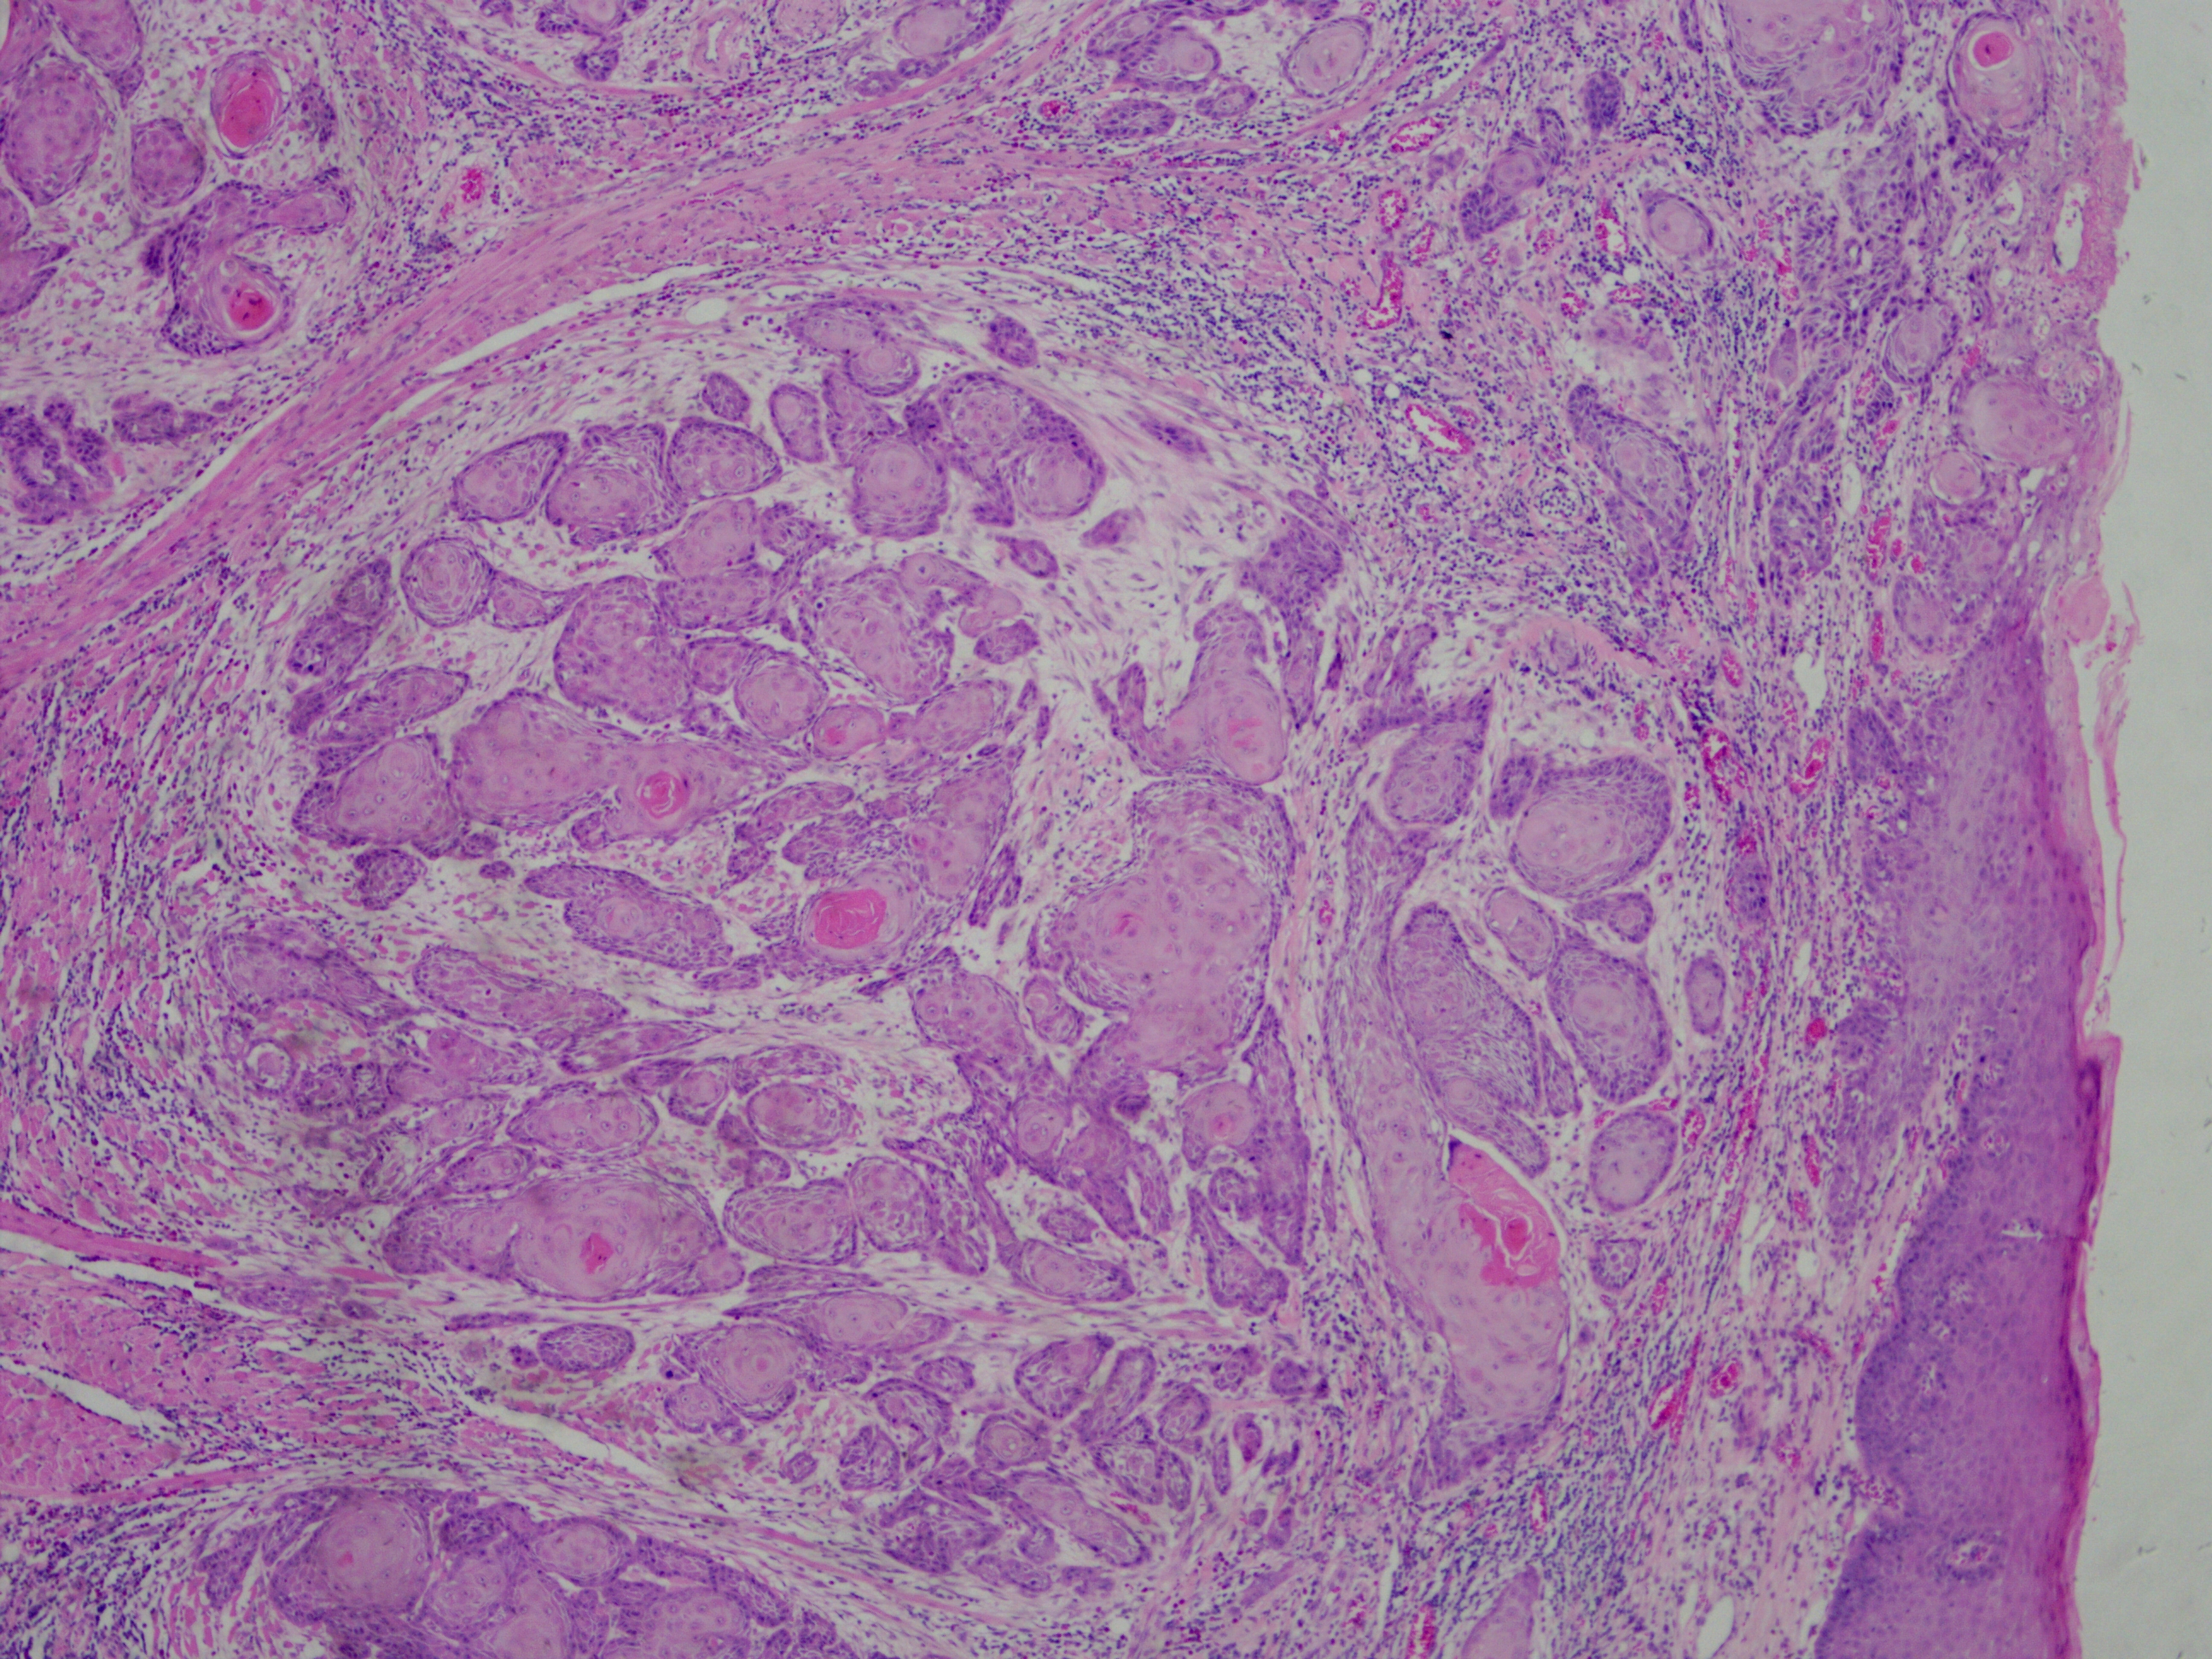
Image 1: H&E stain, total magnification 40×.
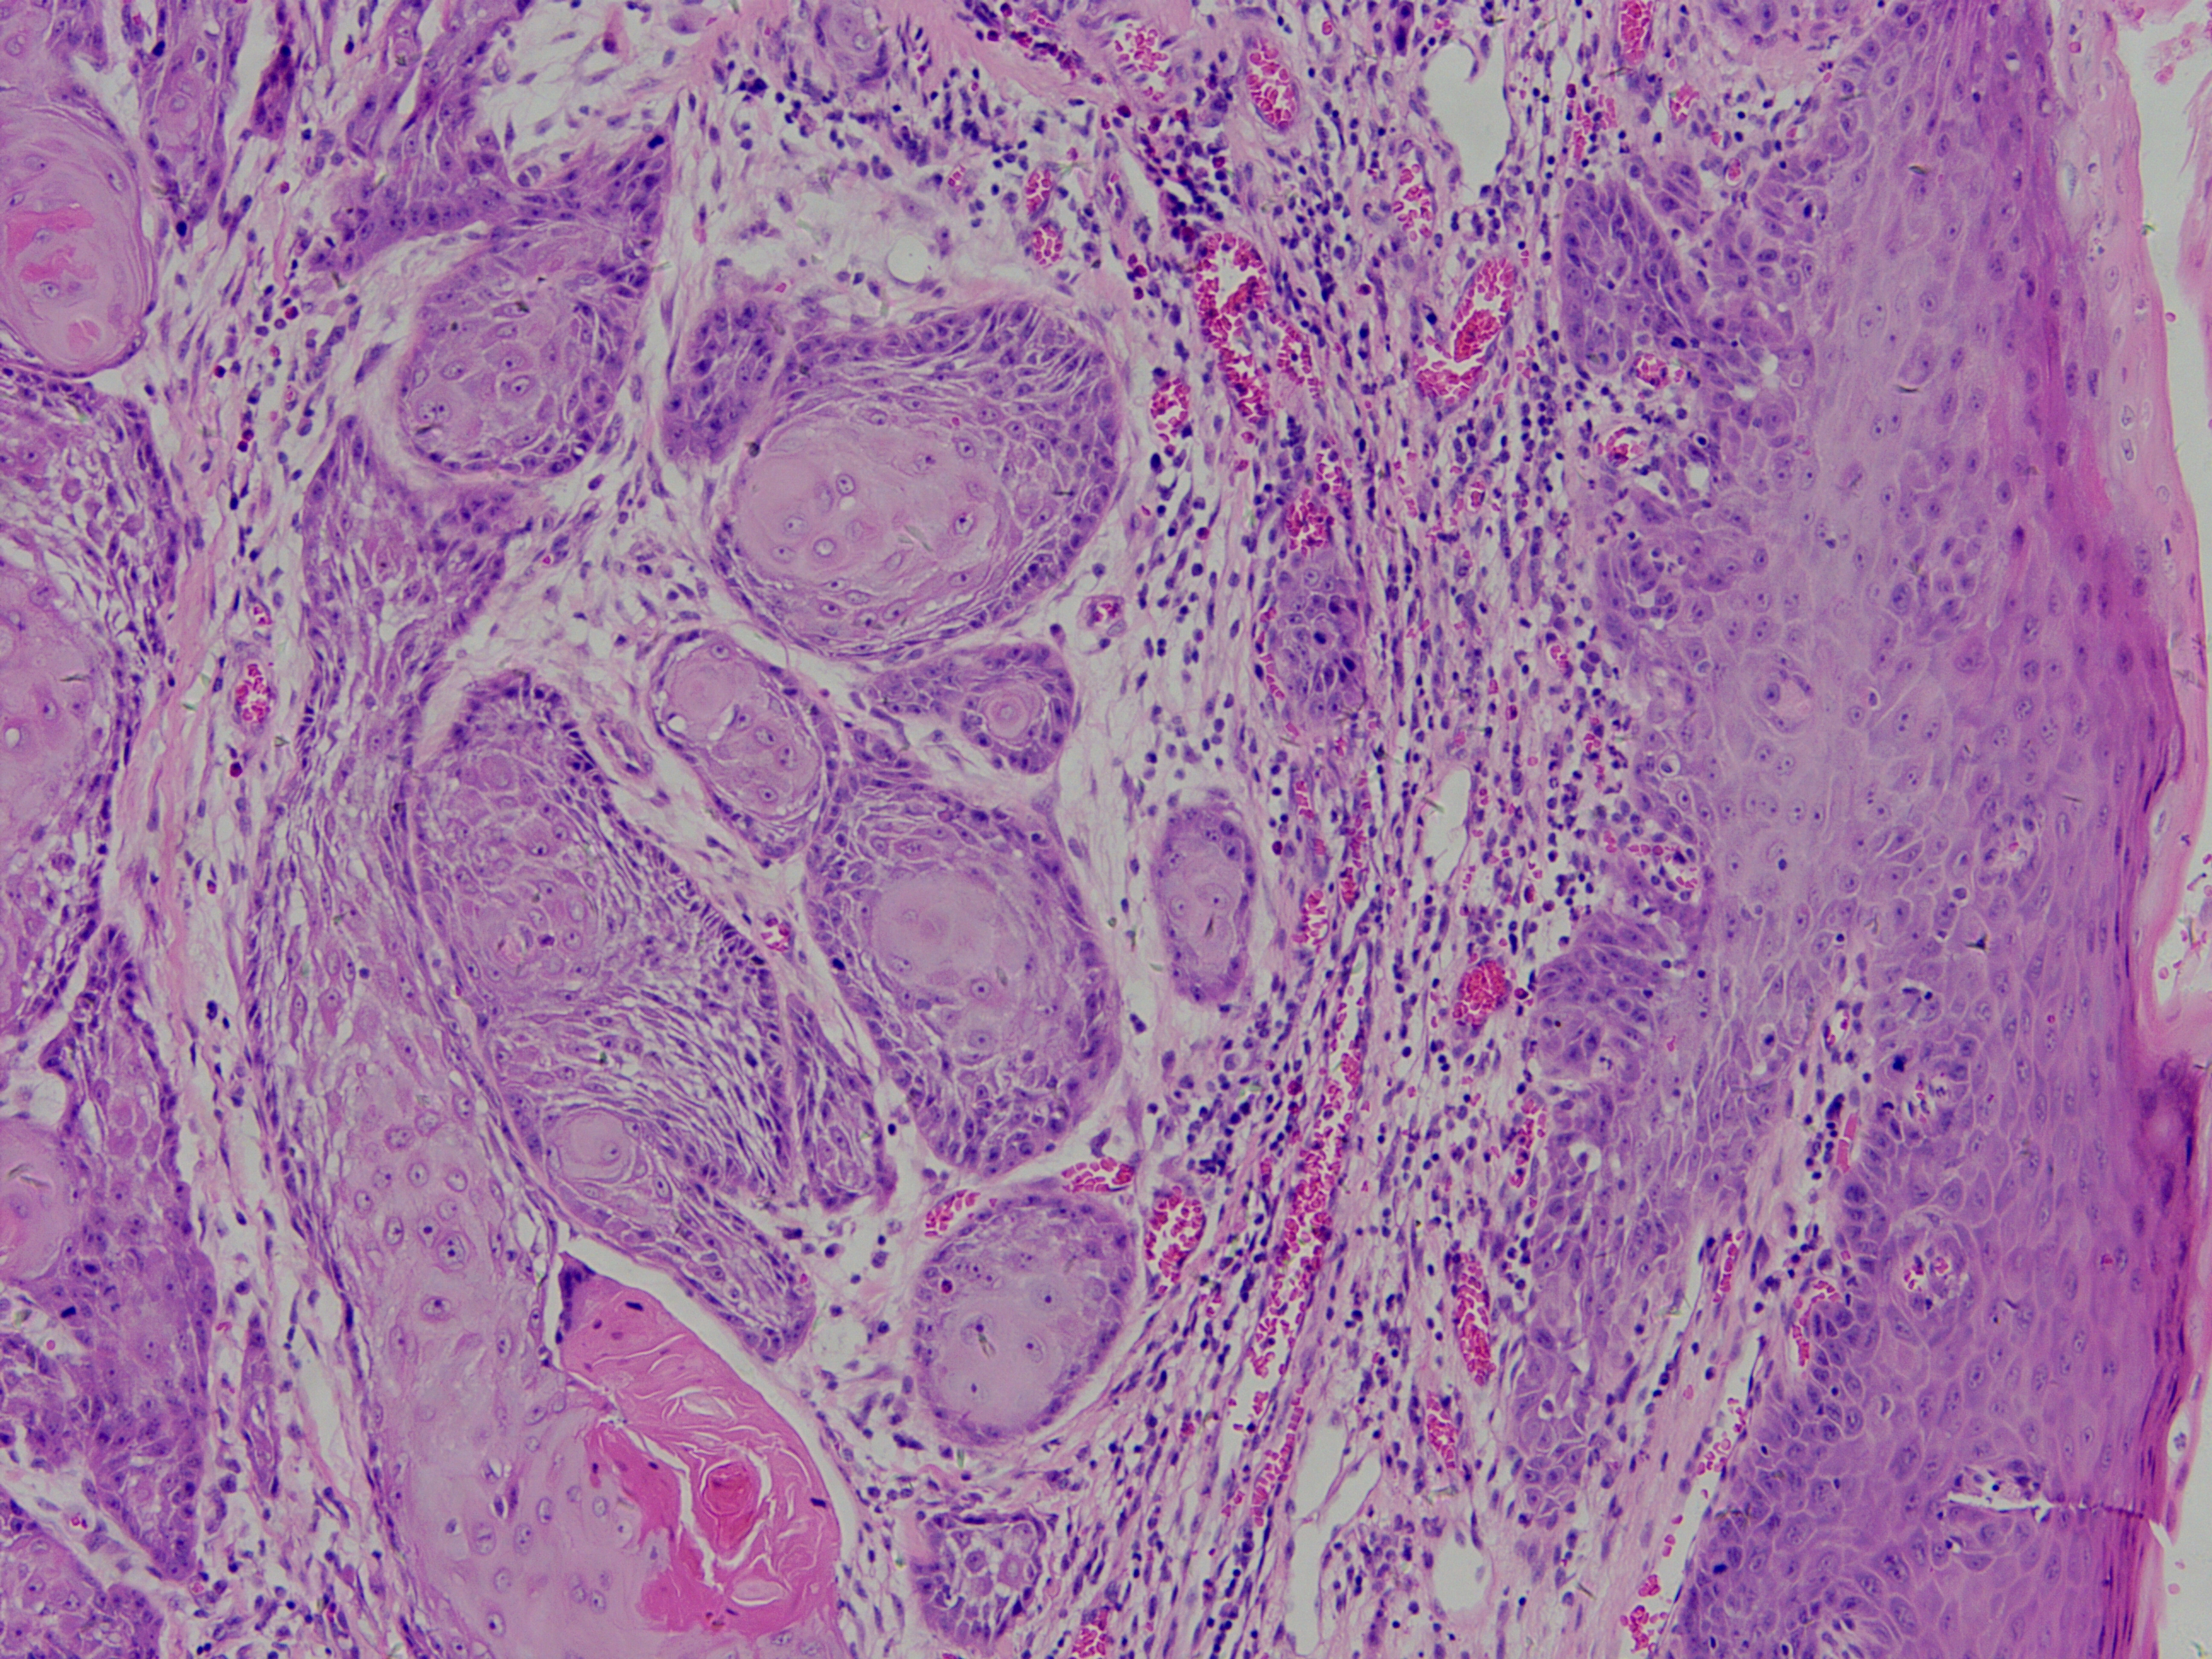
Image 2: H&E stain, total magnification 100×.
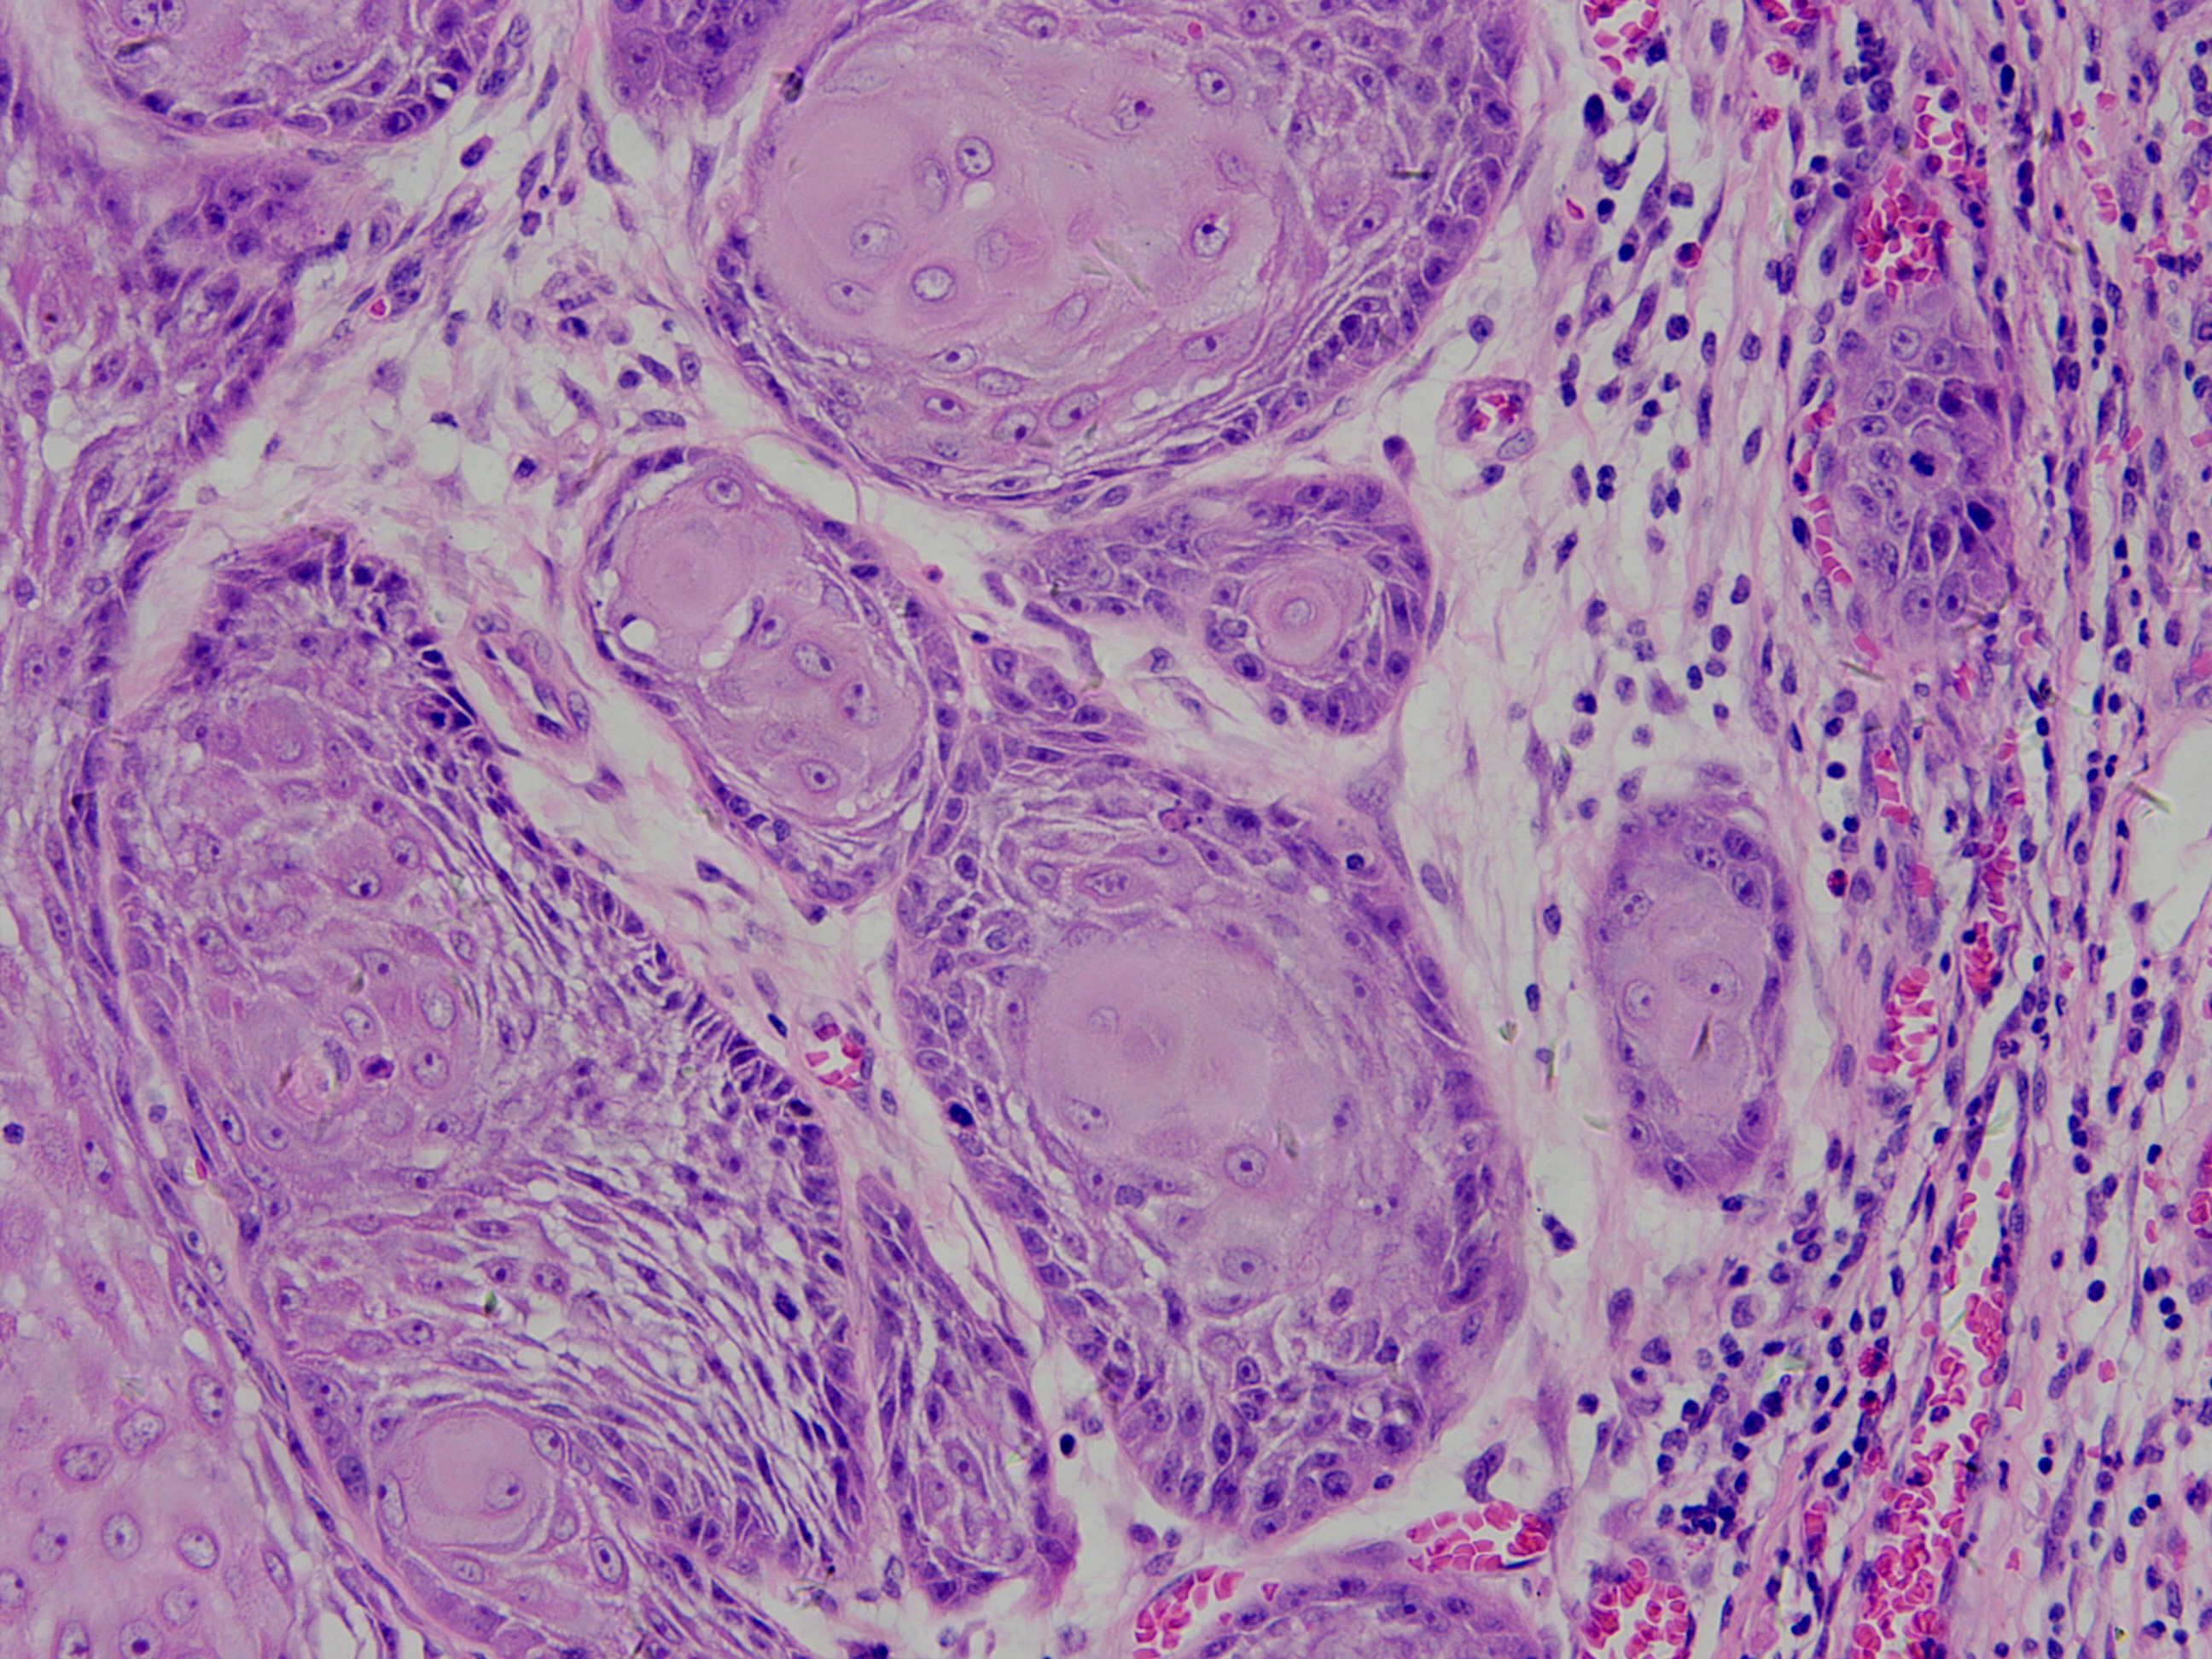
Image 3: H&E stain, total magnification 200×.
H&E section from the tongue showing the lesion.
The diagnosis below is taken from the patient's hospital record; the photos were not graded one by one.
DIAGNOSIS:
Squamous cell carcinoma, well differentiated.